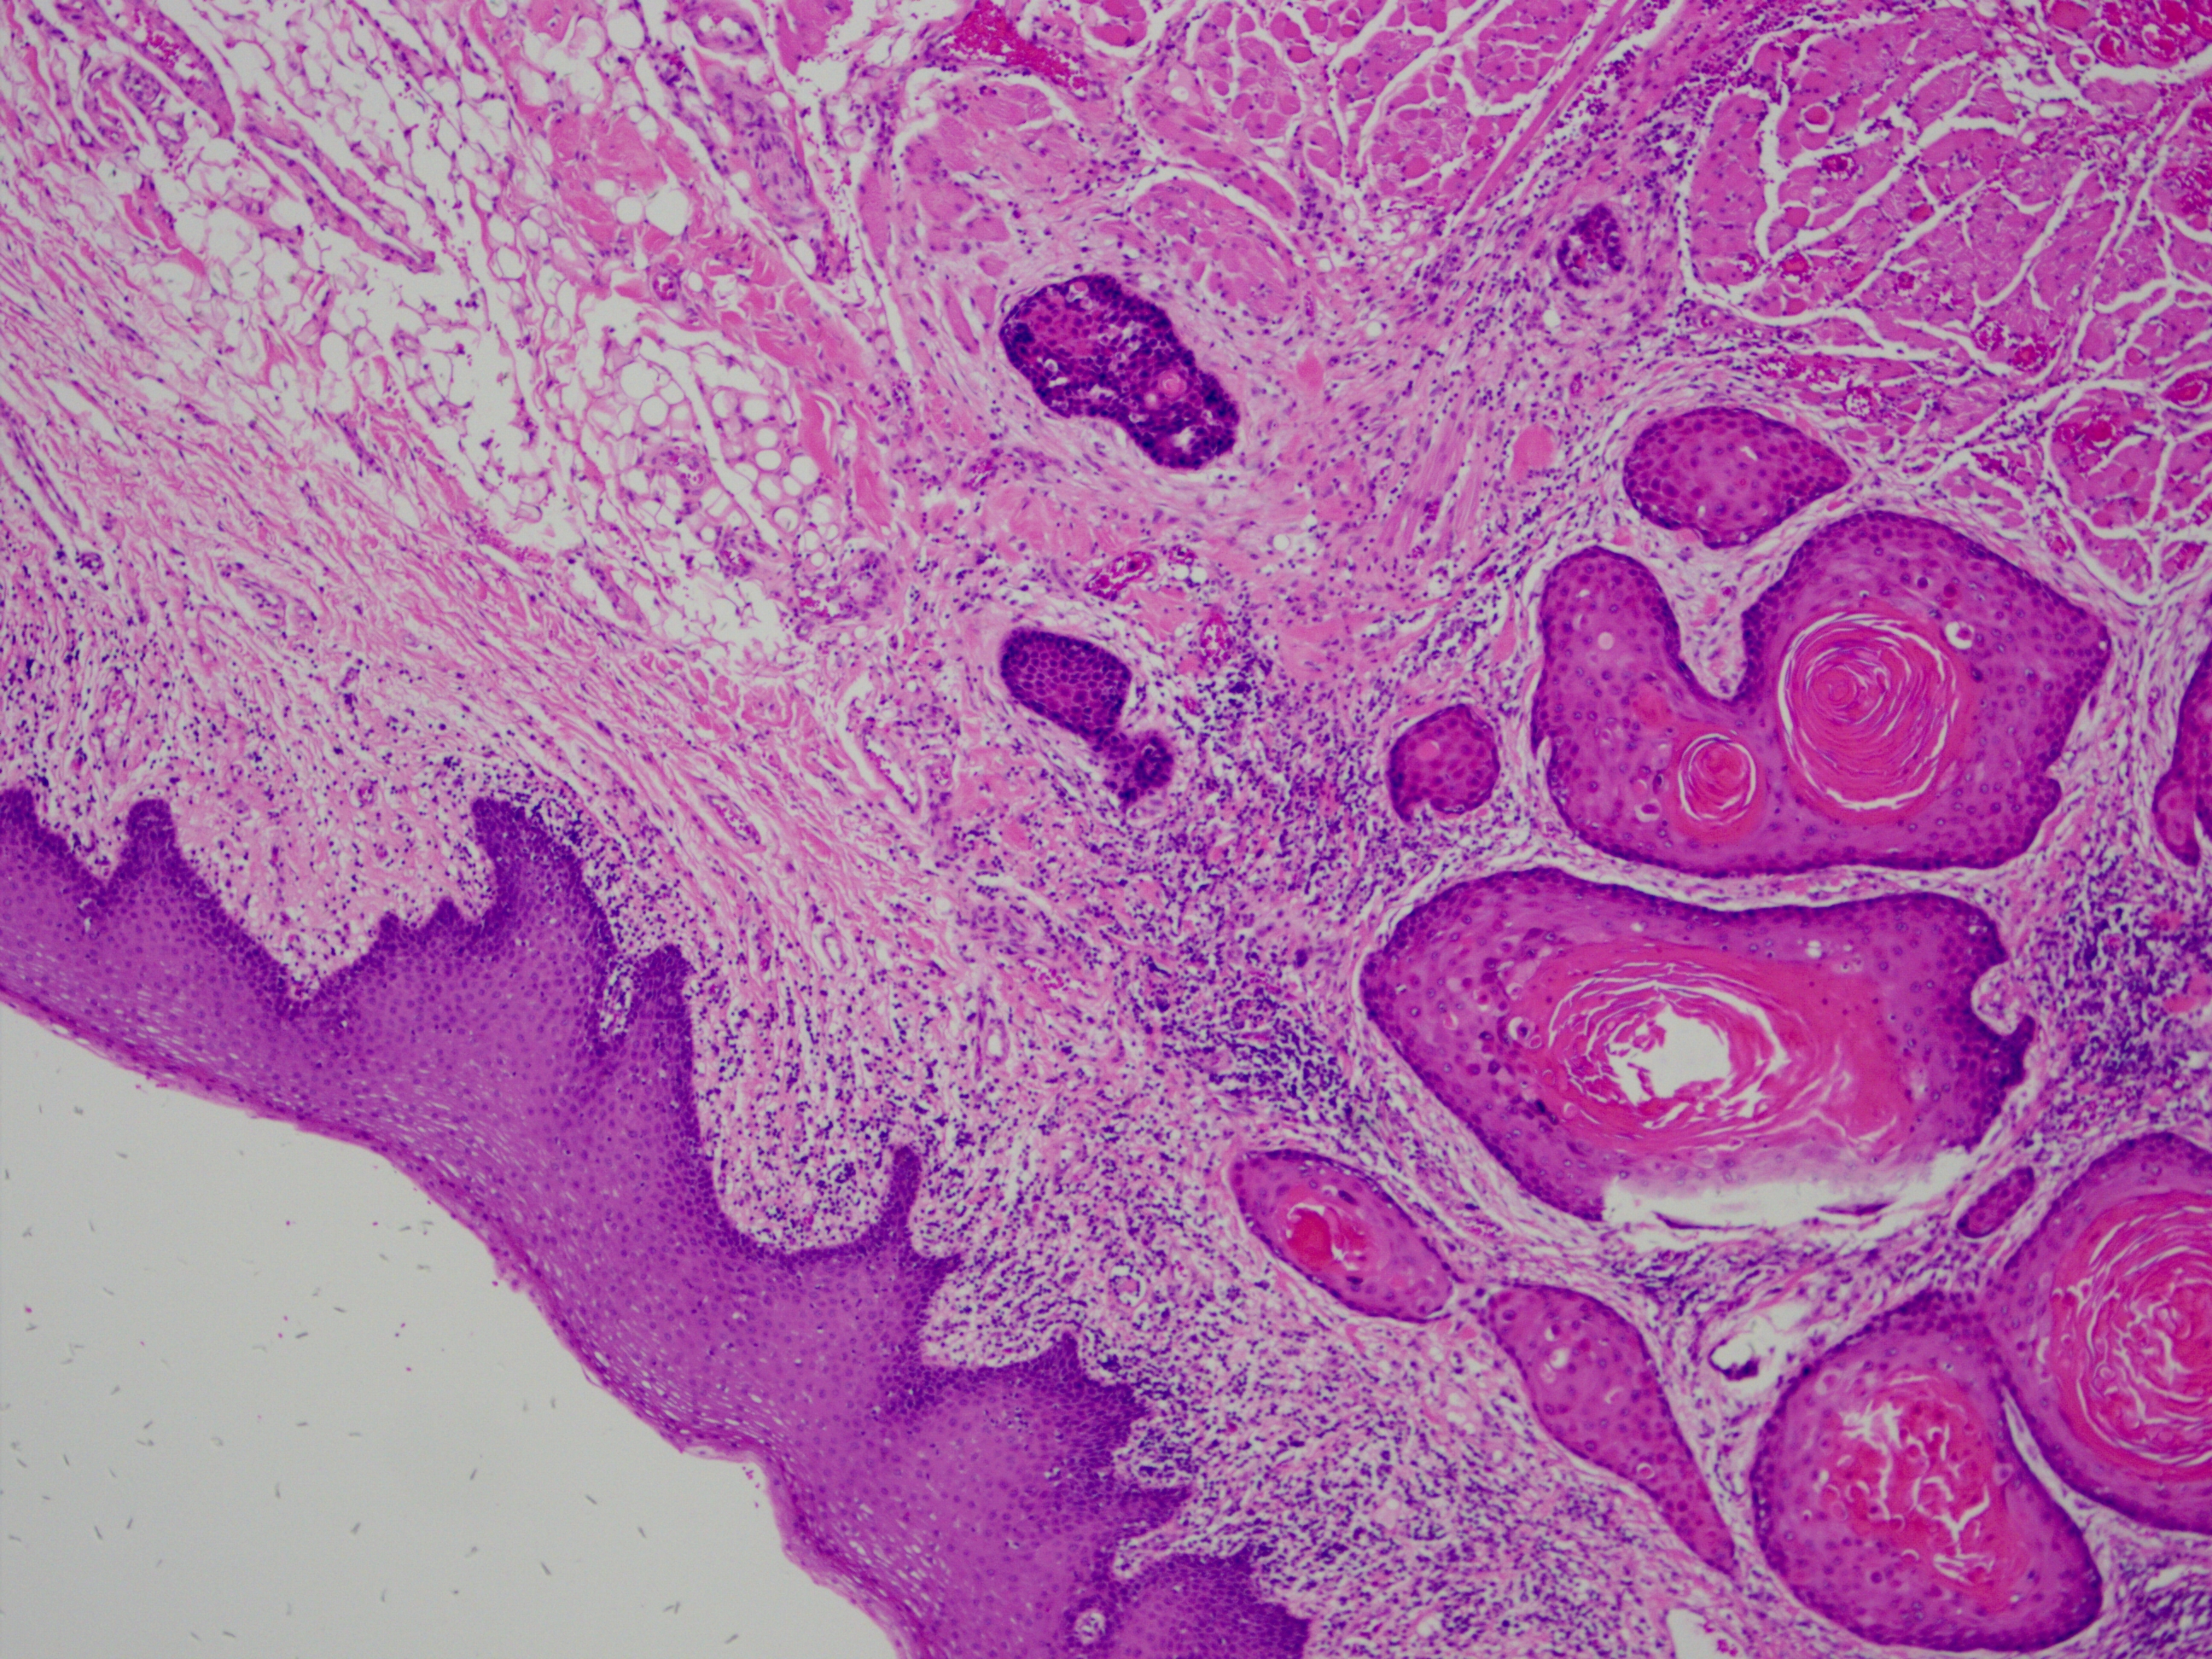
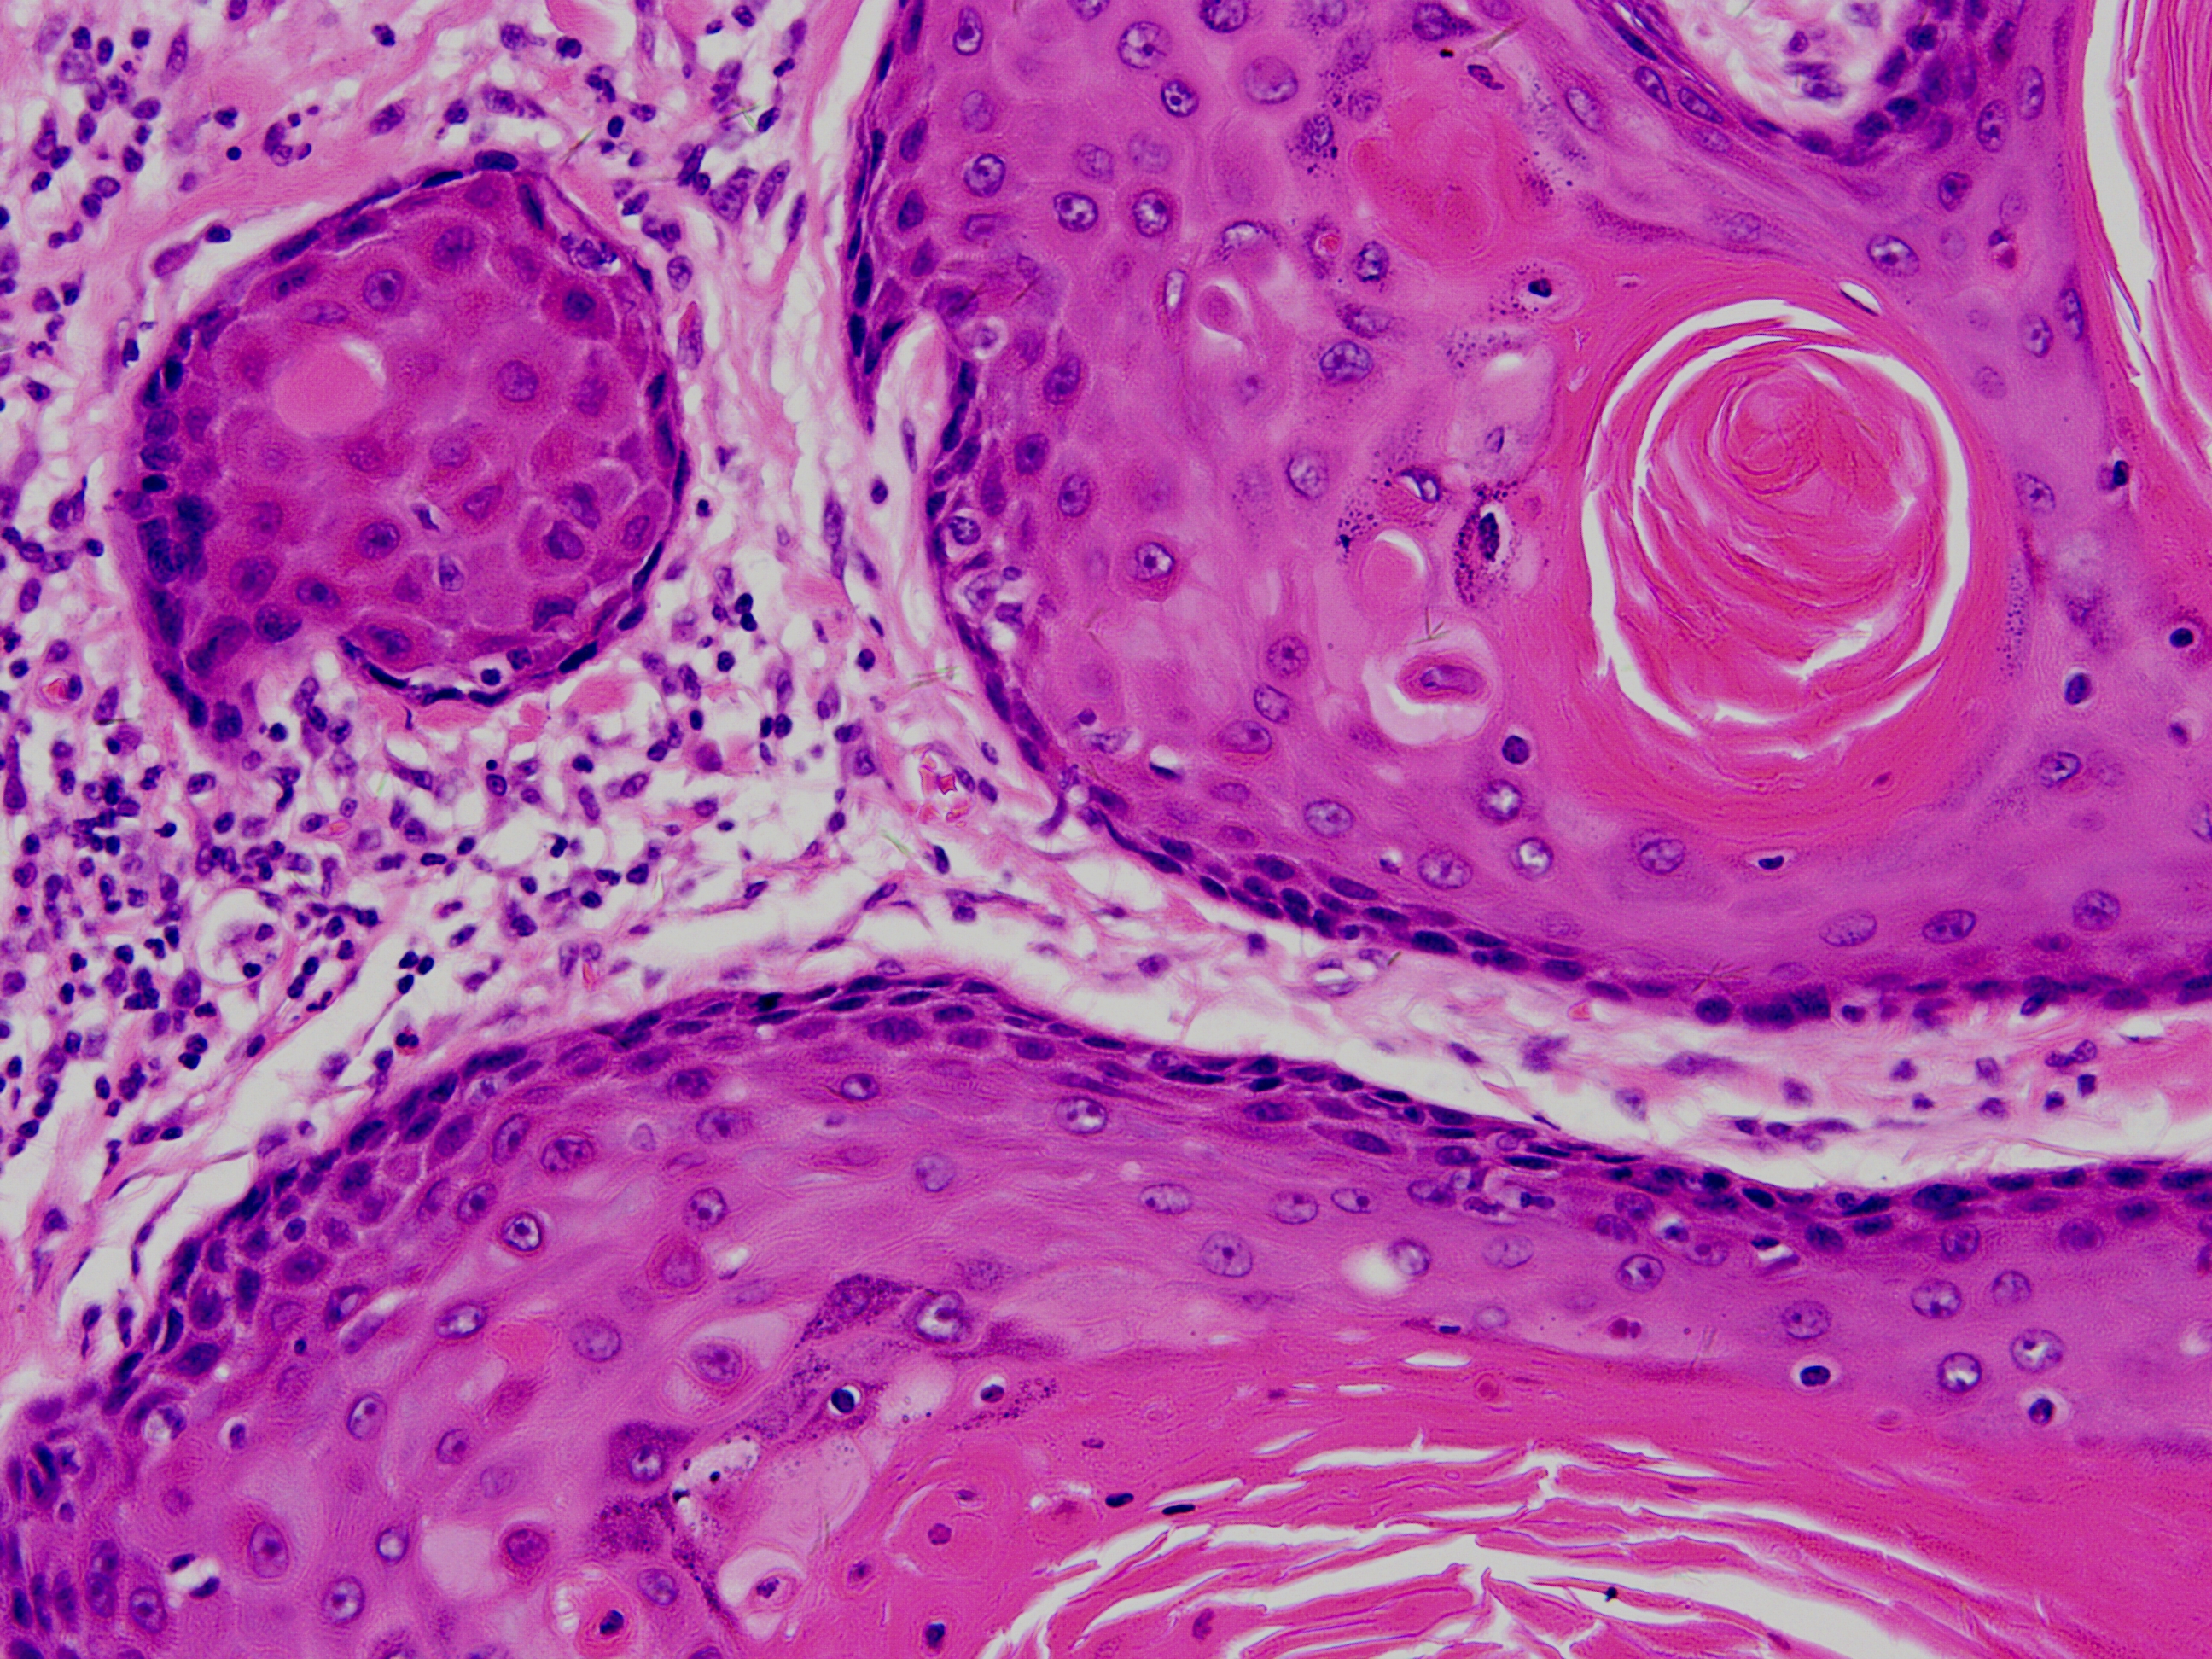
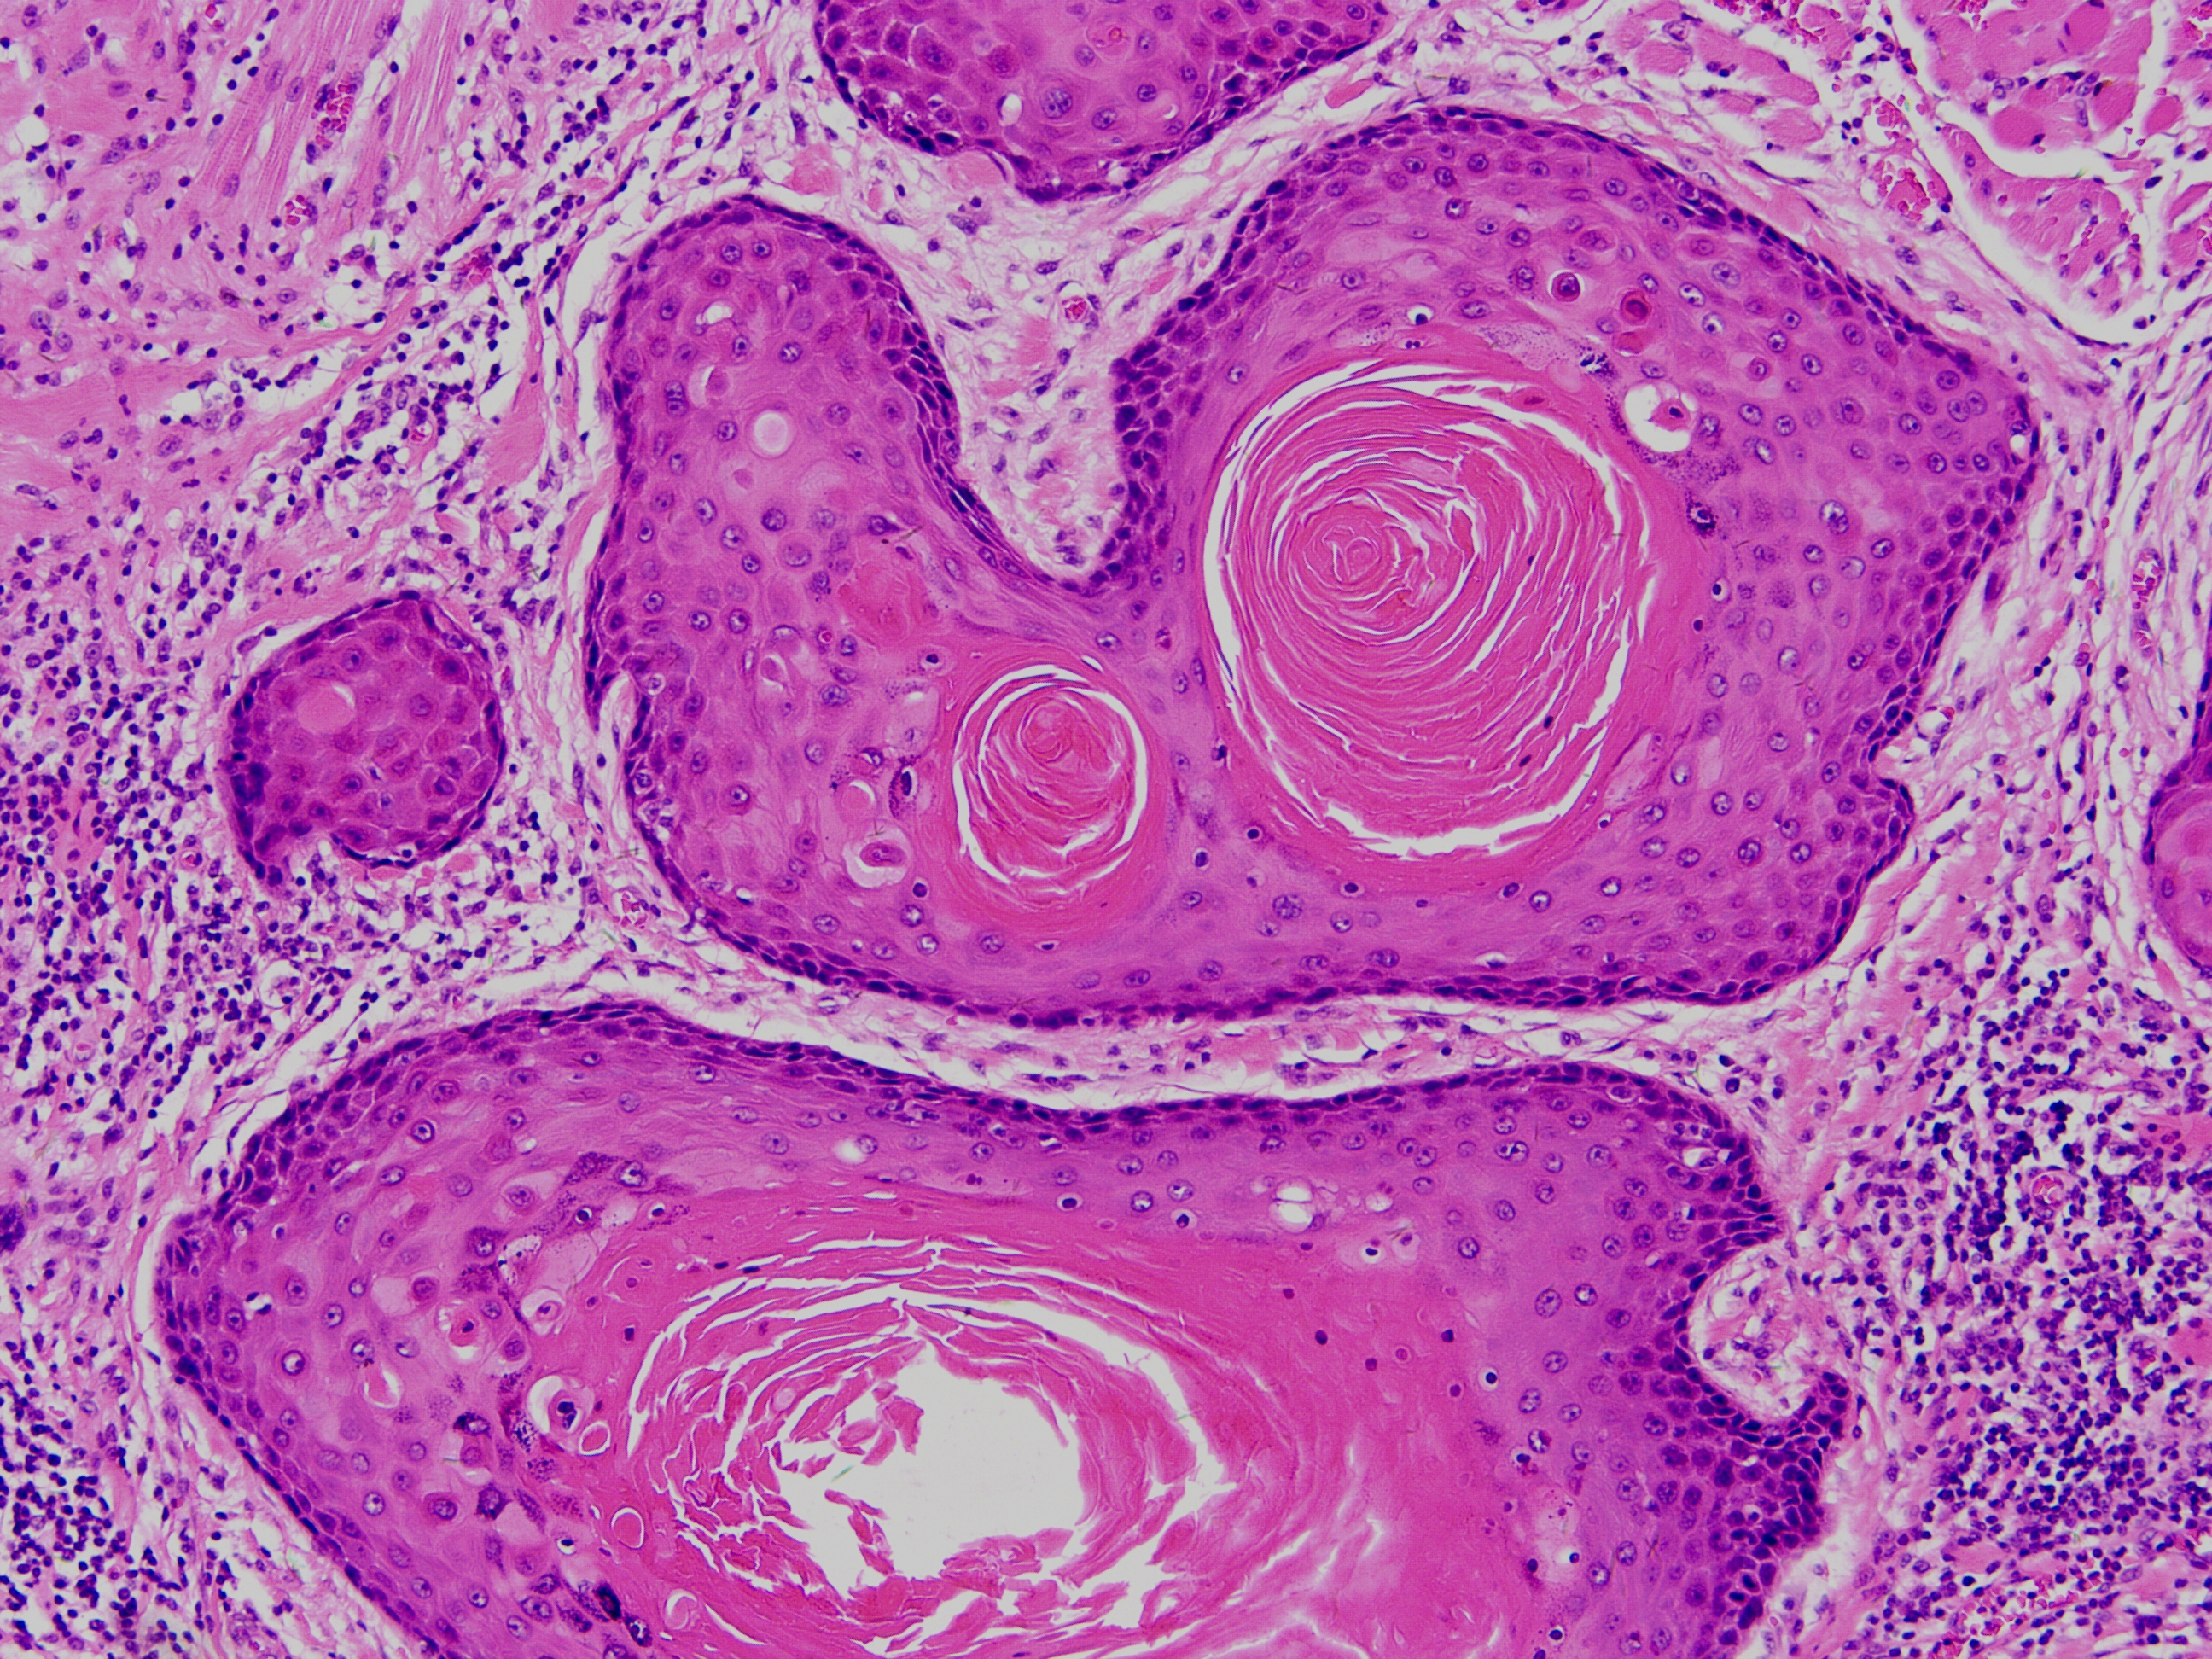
Three views of one area with objectives of 4×, 20× and 10×, in that order: a lesion removed from the tongue, stained with H&E, showing the lesion.
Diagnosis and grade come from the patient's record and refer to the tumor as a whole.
The patient's tumor was reported as well differentiated squamous cell carcinoma of the tongue.